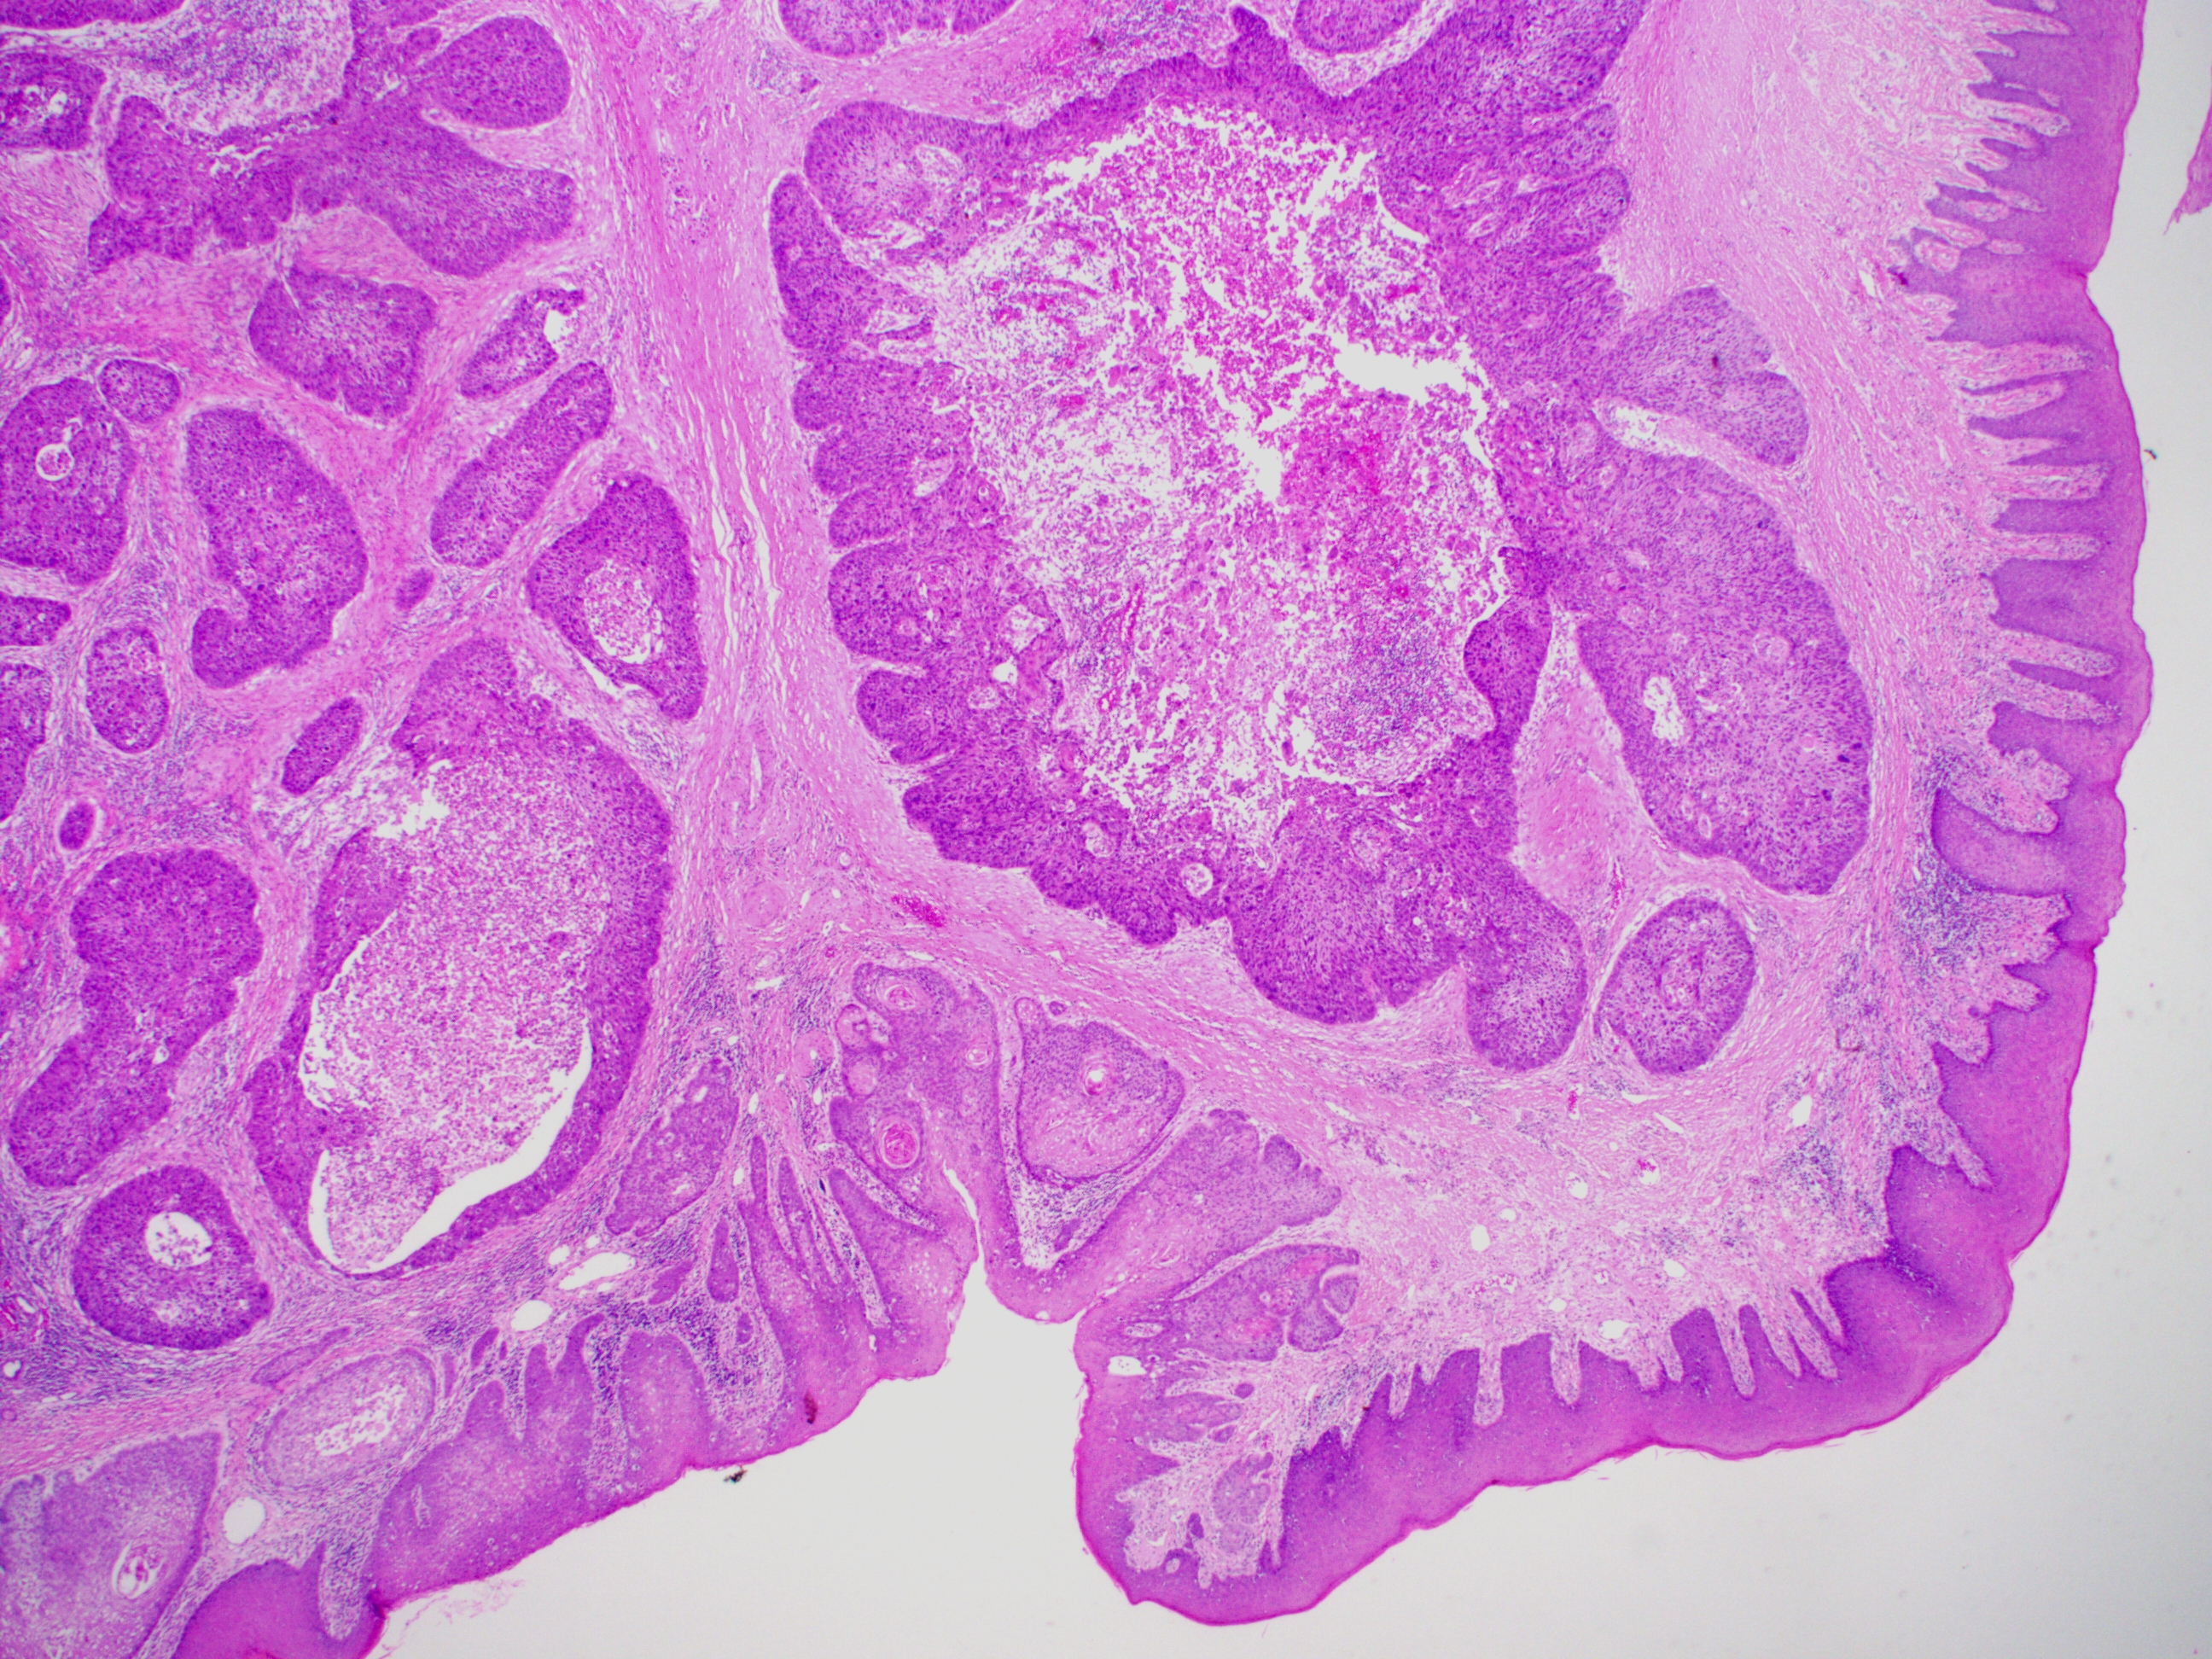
View 1: original magnification ×20.
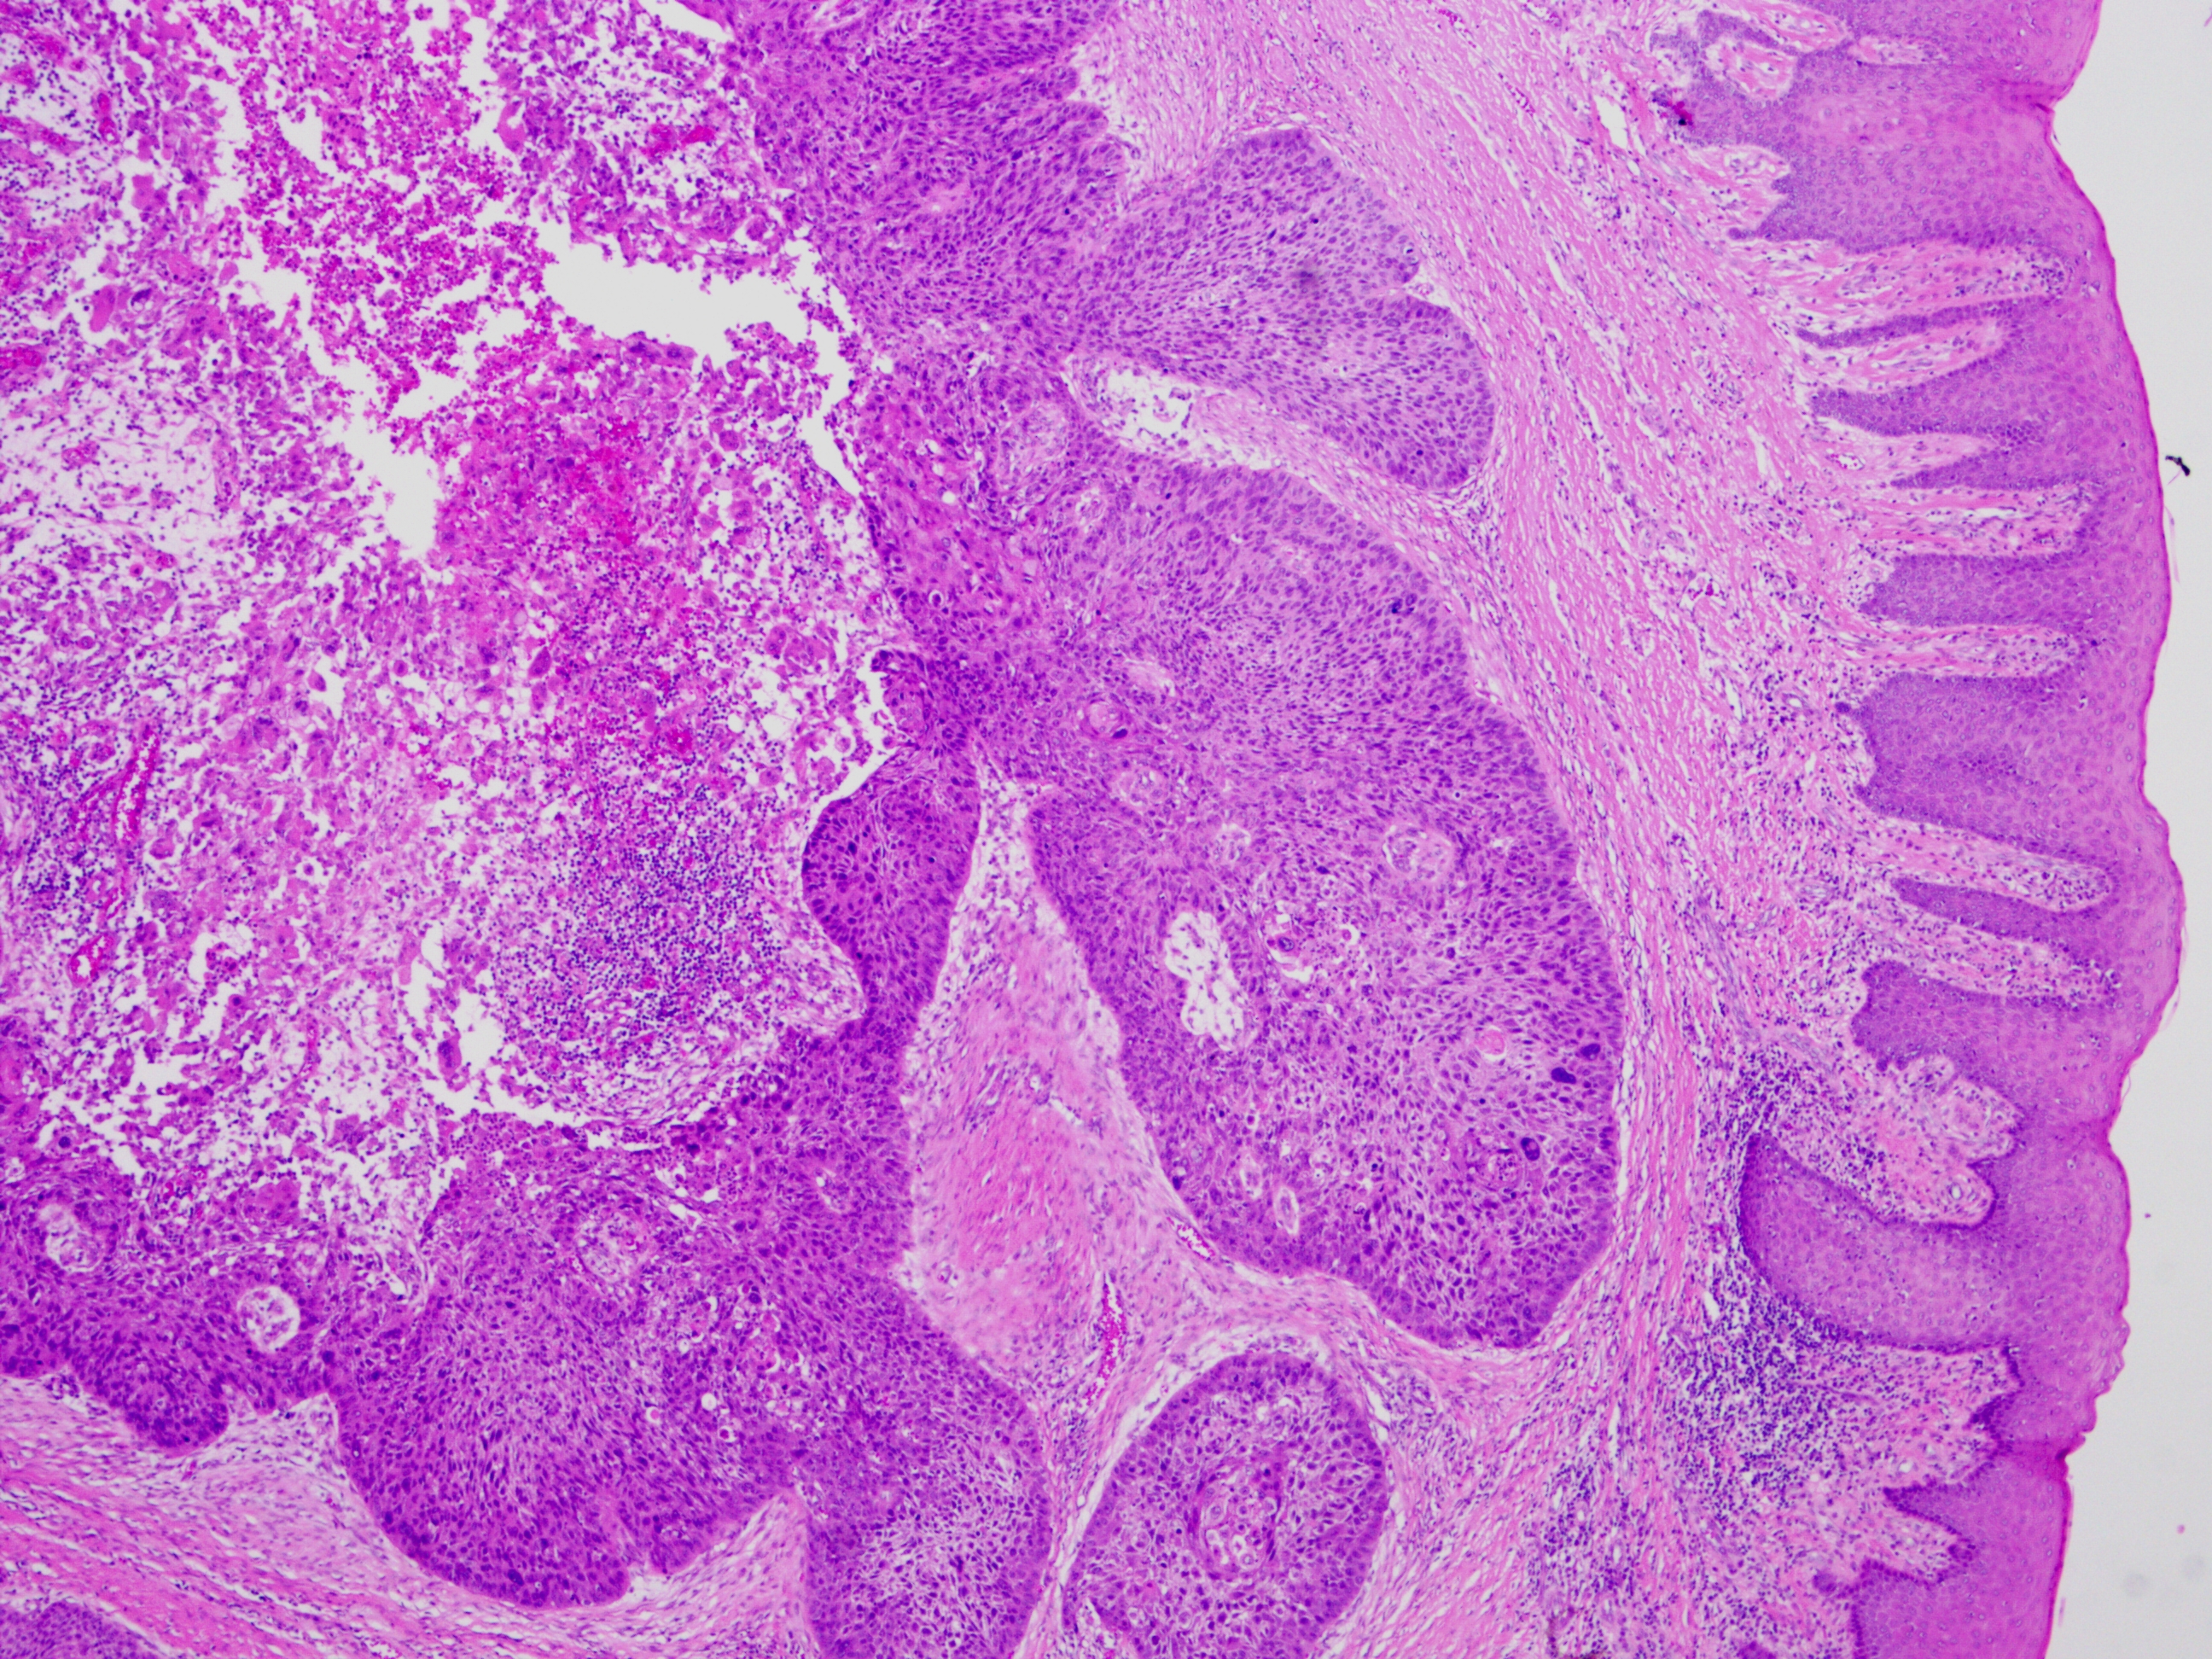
View 2: original magnification ×40.
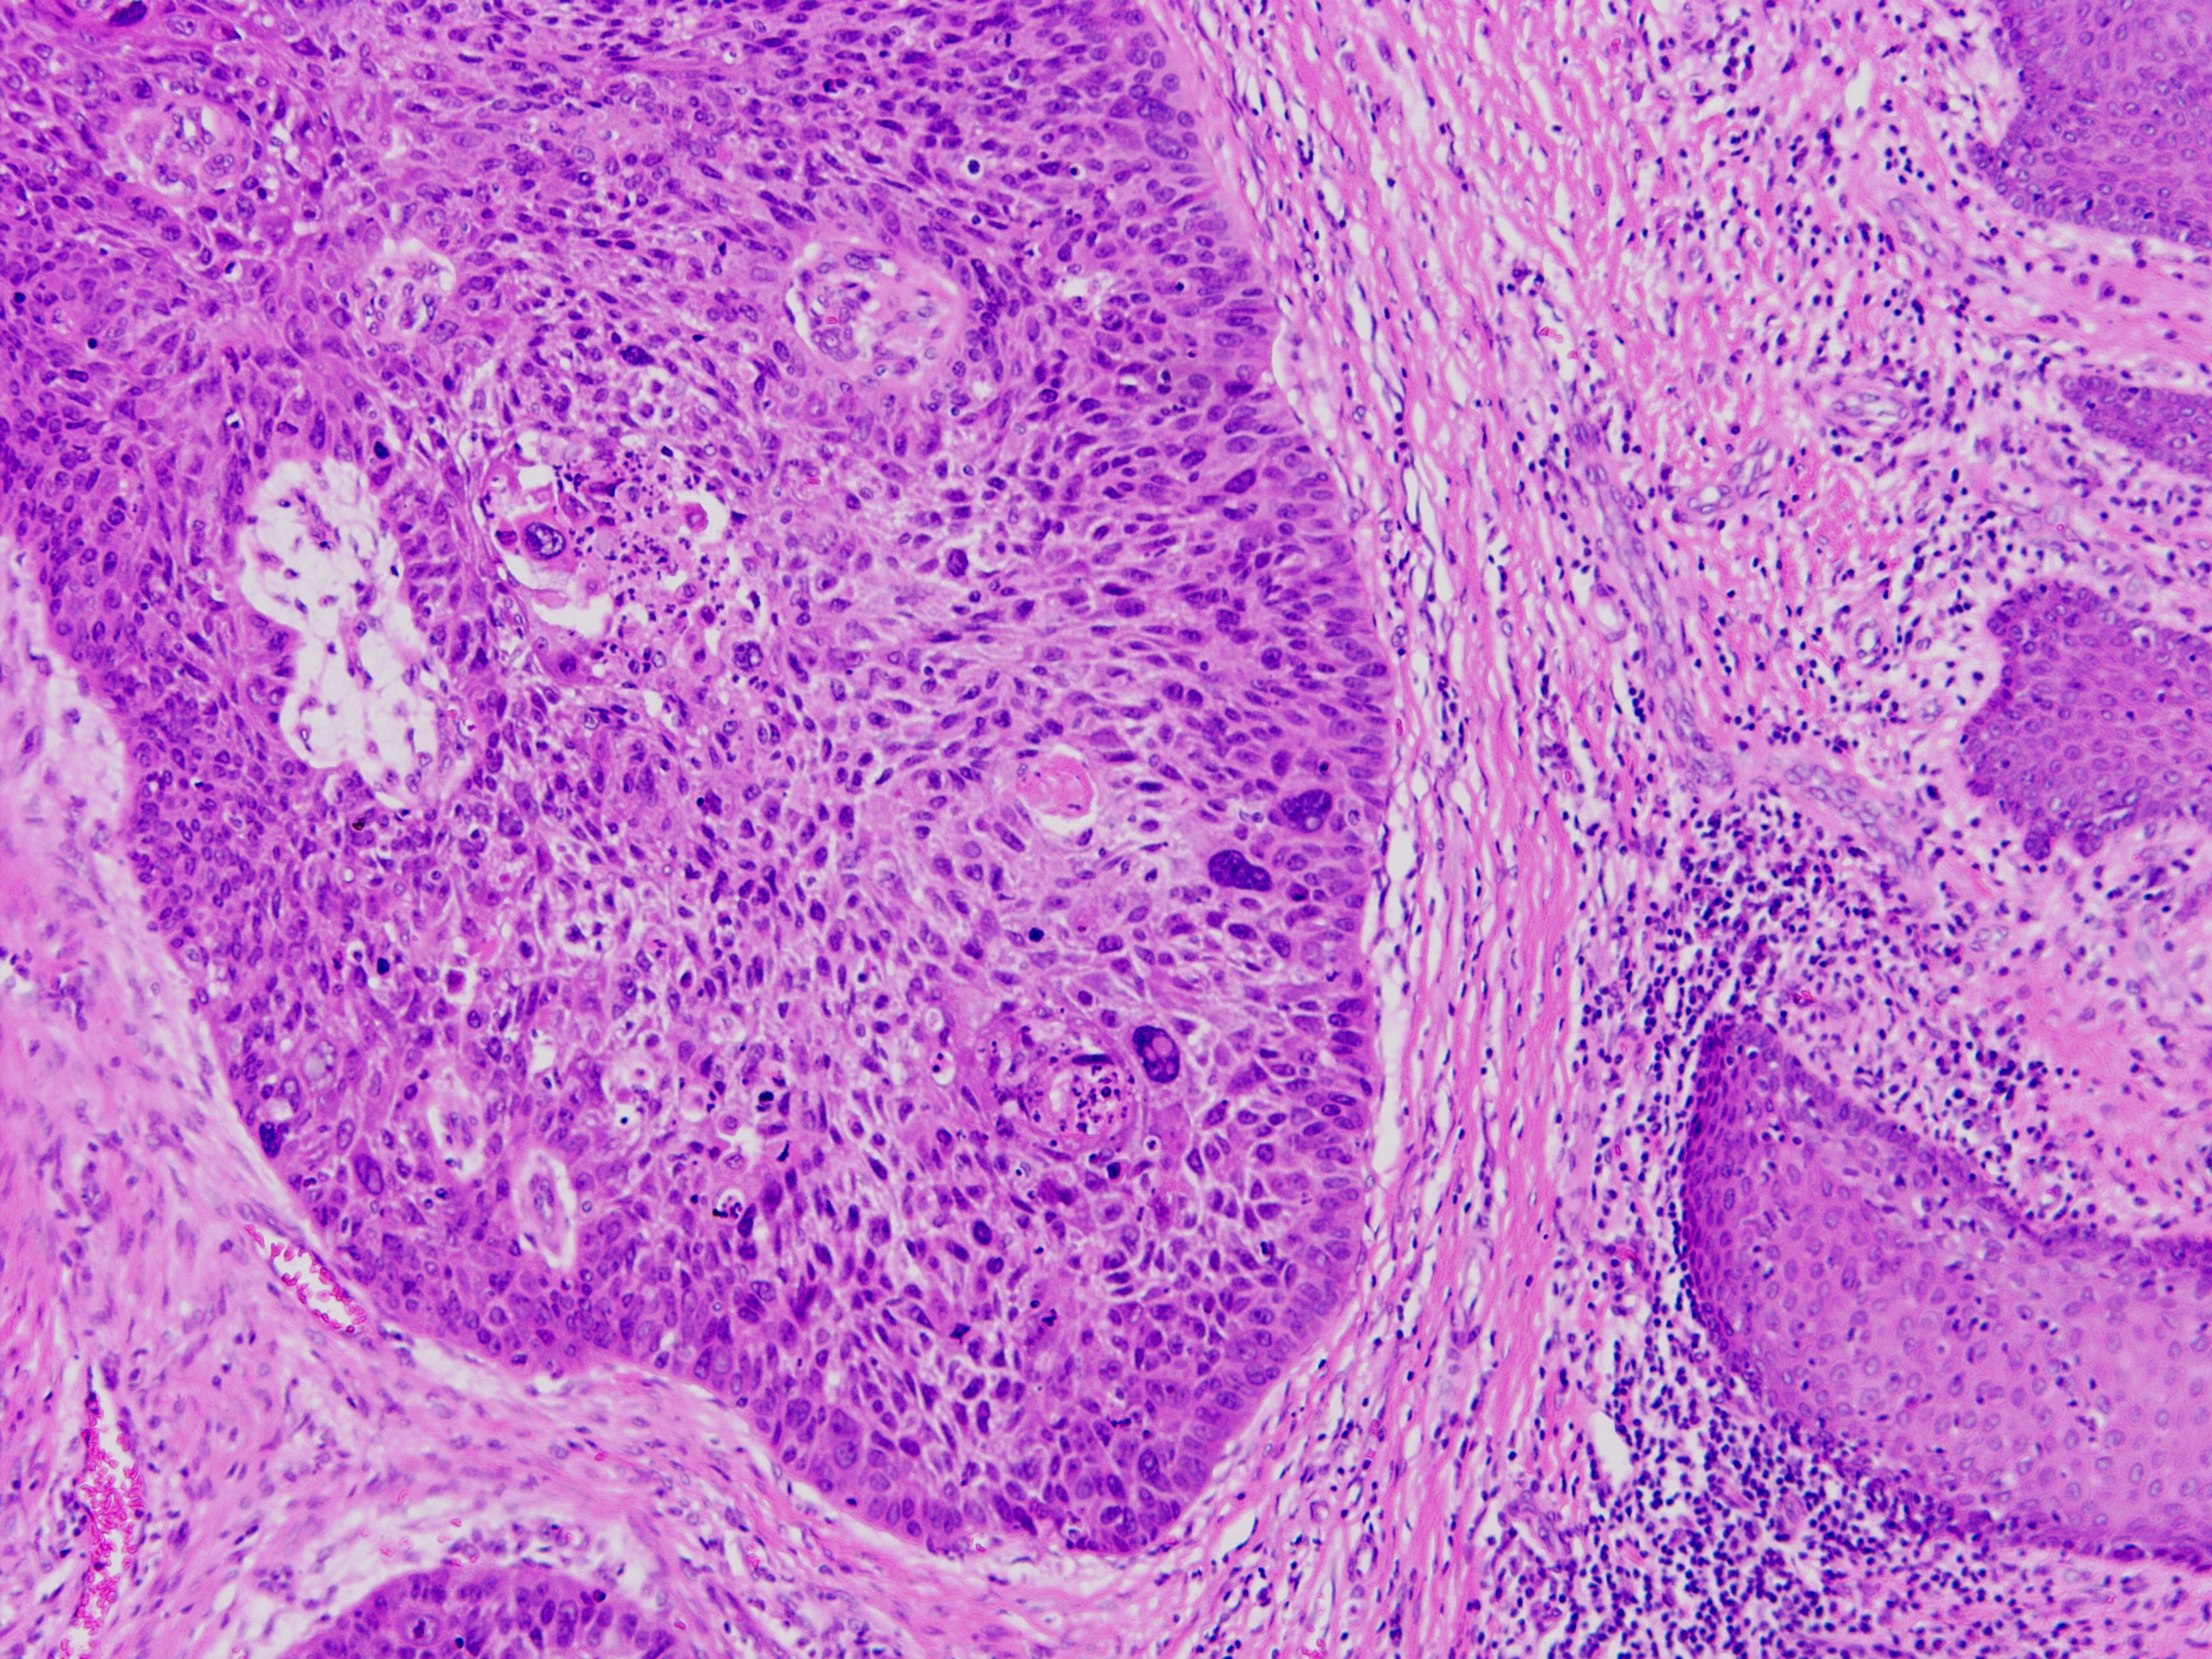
View 3: original magnification ×100.
Three microscope photos: a lesion removed from the gingiva or jaw, stained with H&E, showing the tumor.
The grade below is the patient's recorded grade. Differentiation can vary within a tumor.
The recorded diagnosis is squamous cell carcinoma, moderately differentiated.